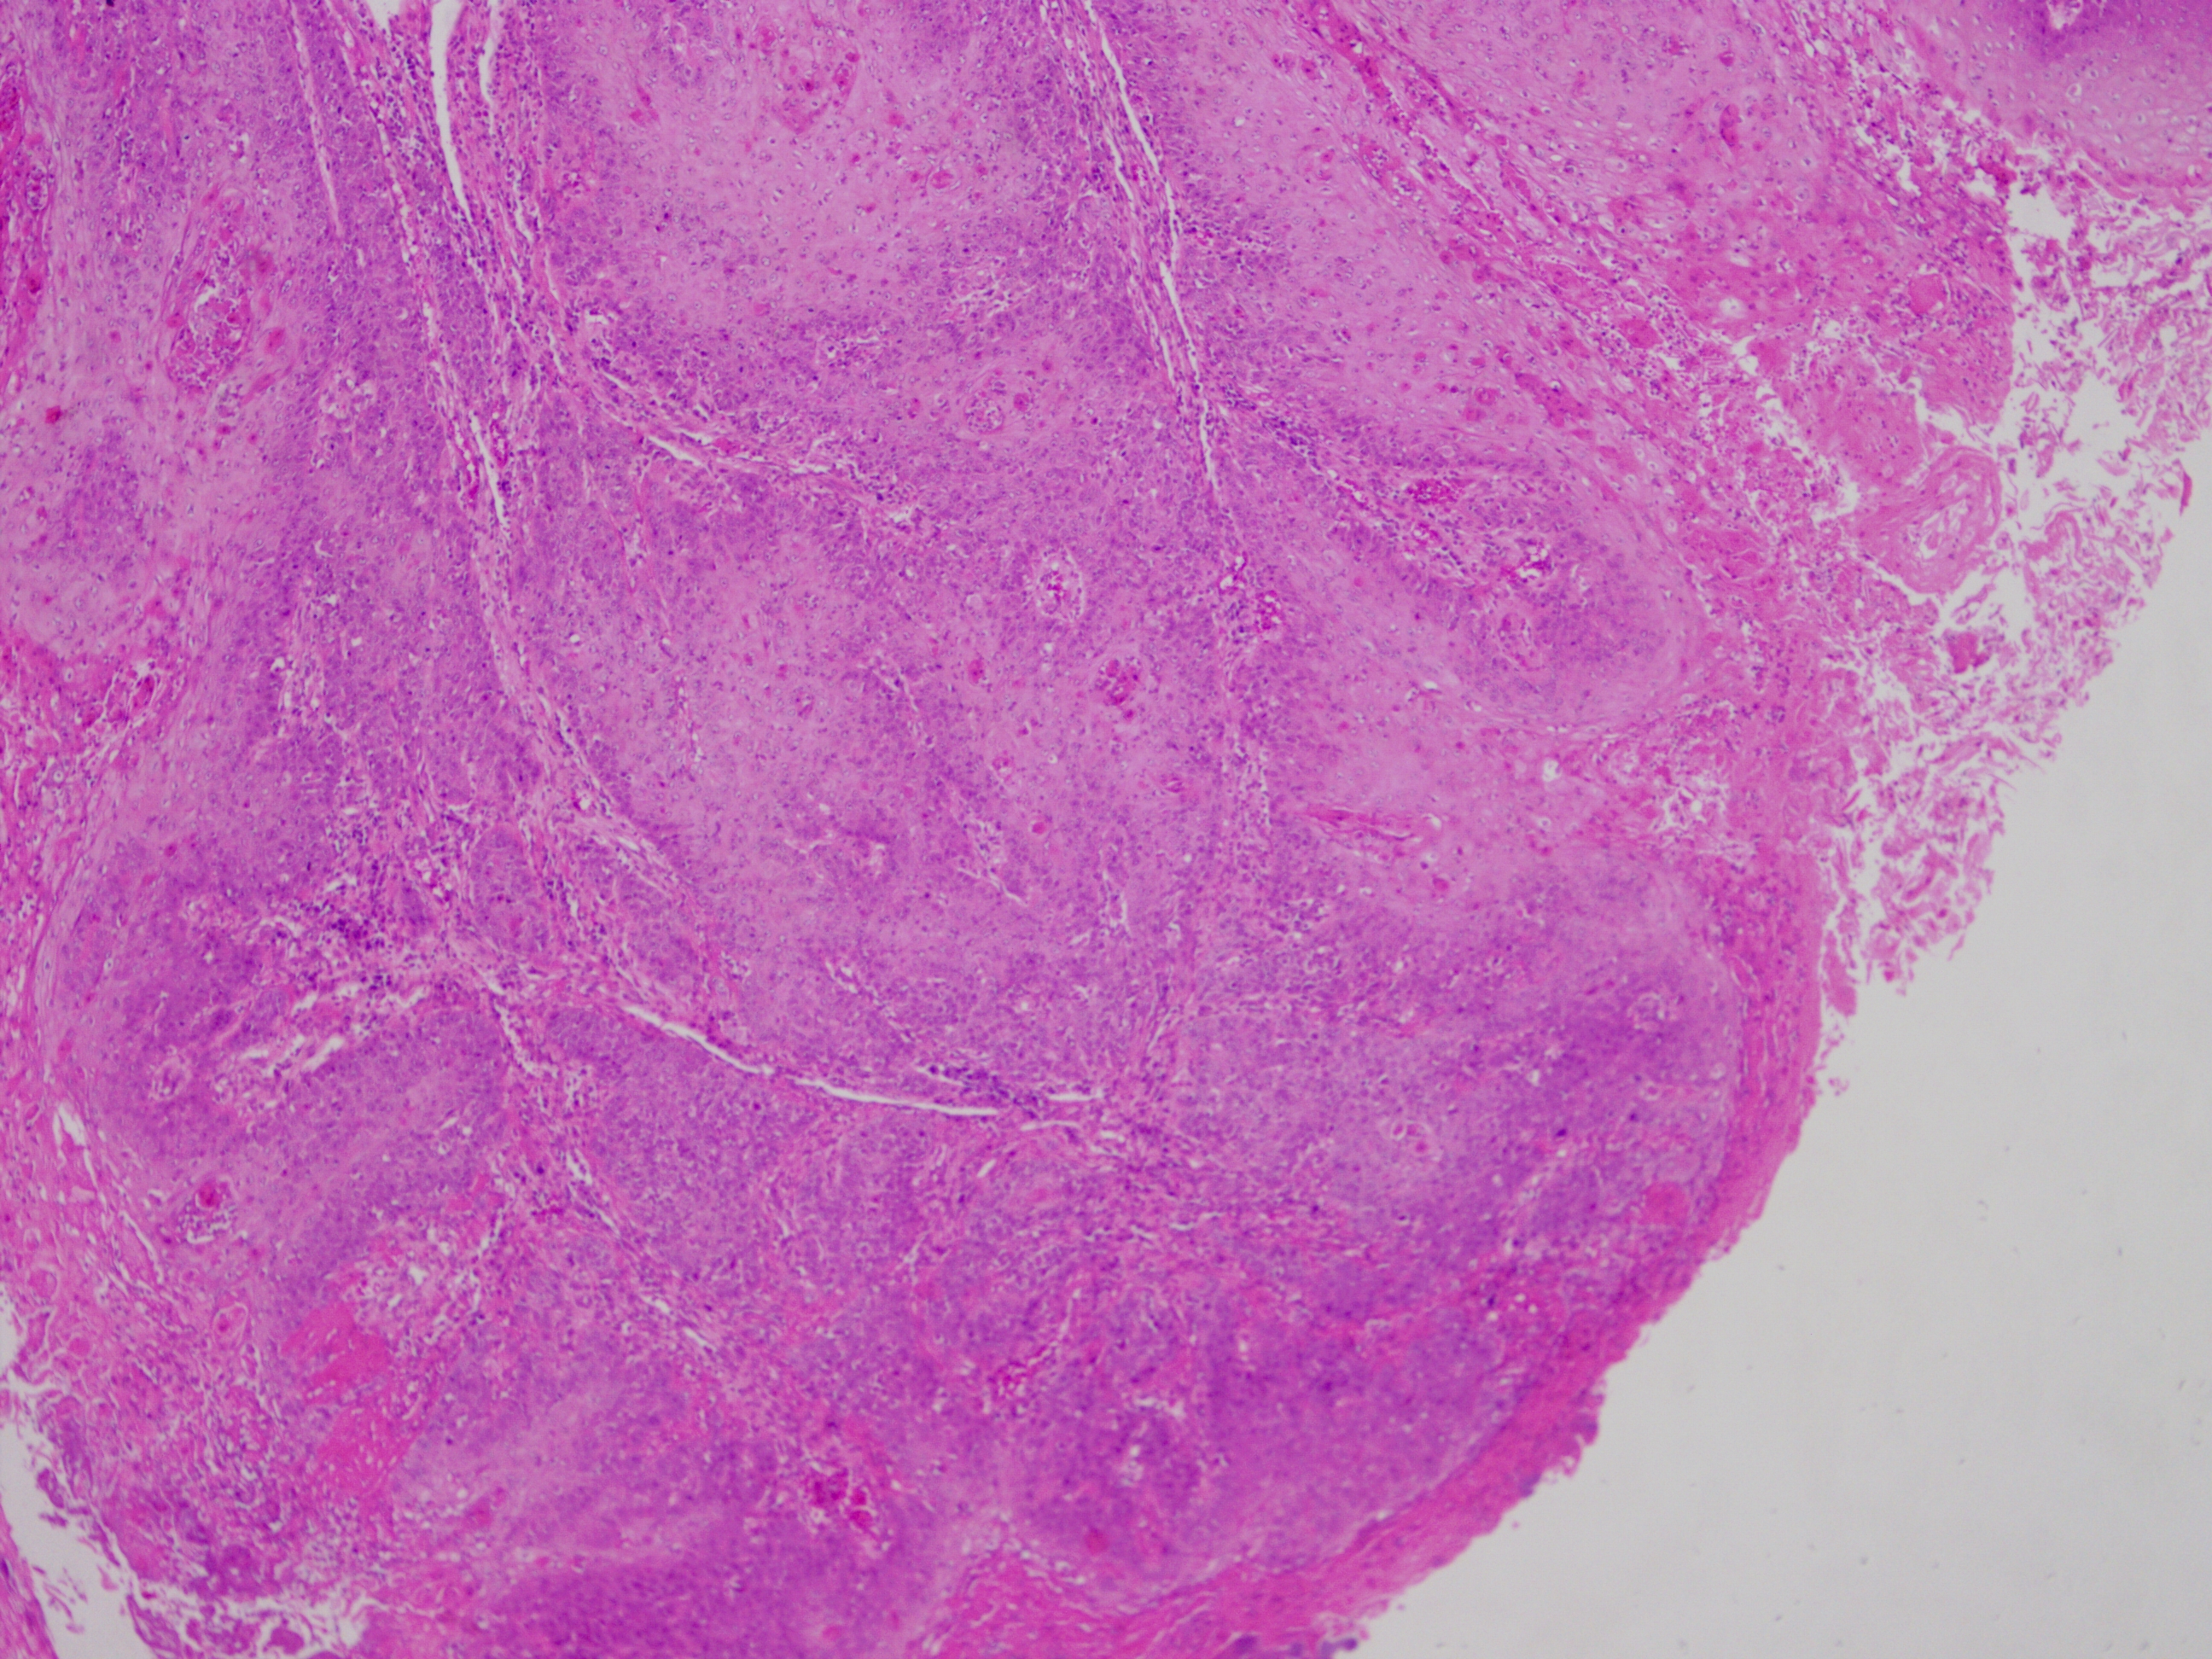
Above: original magnification ×40.
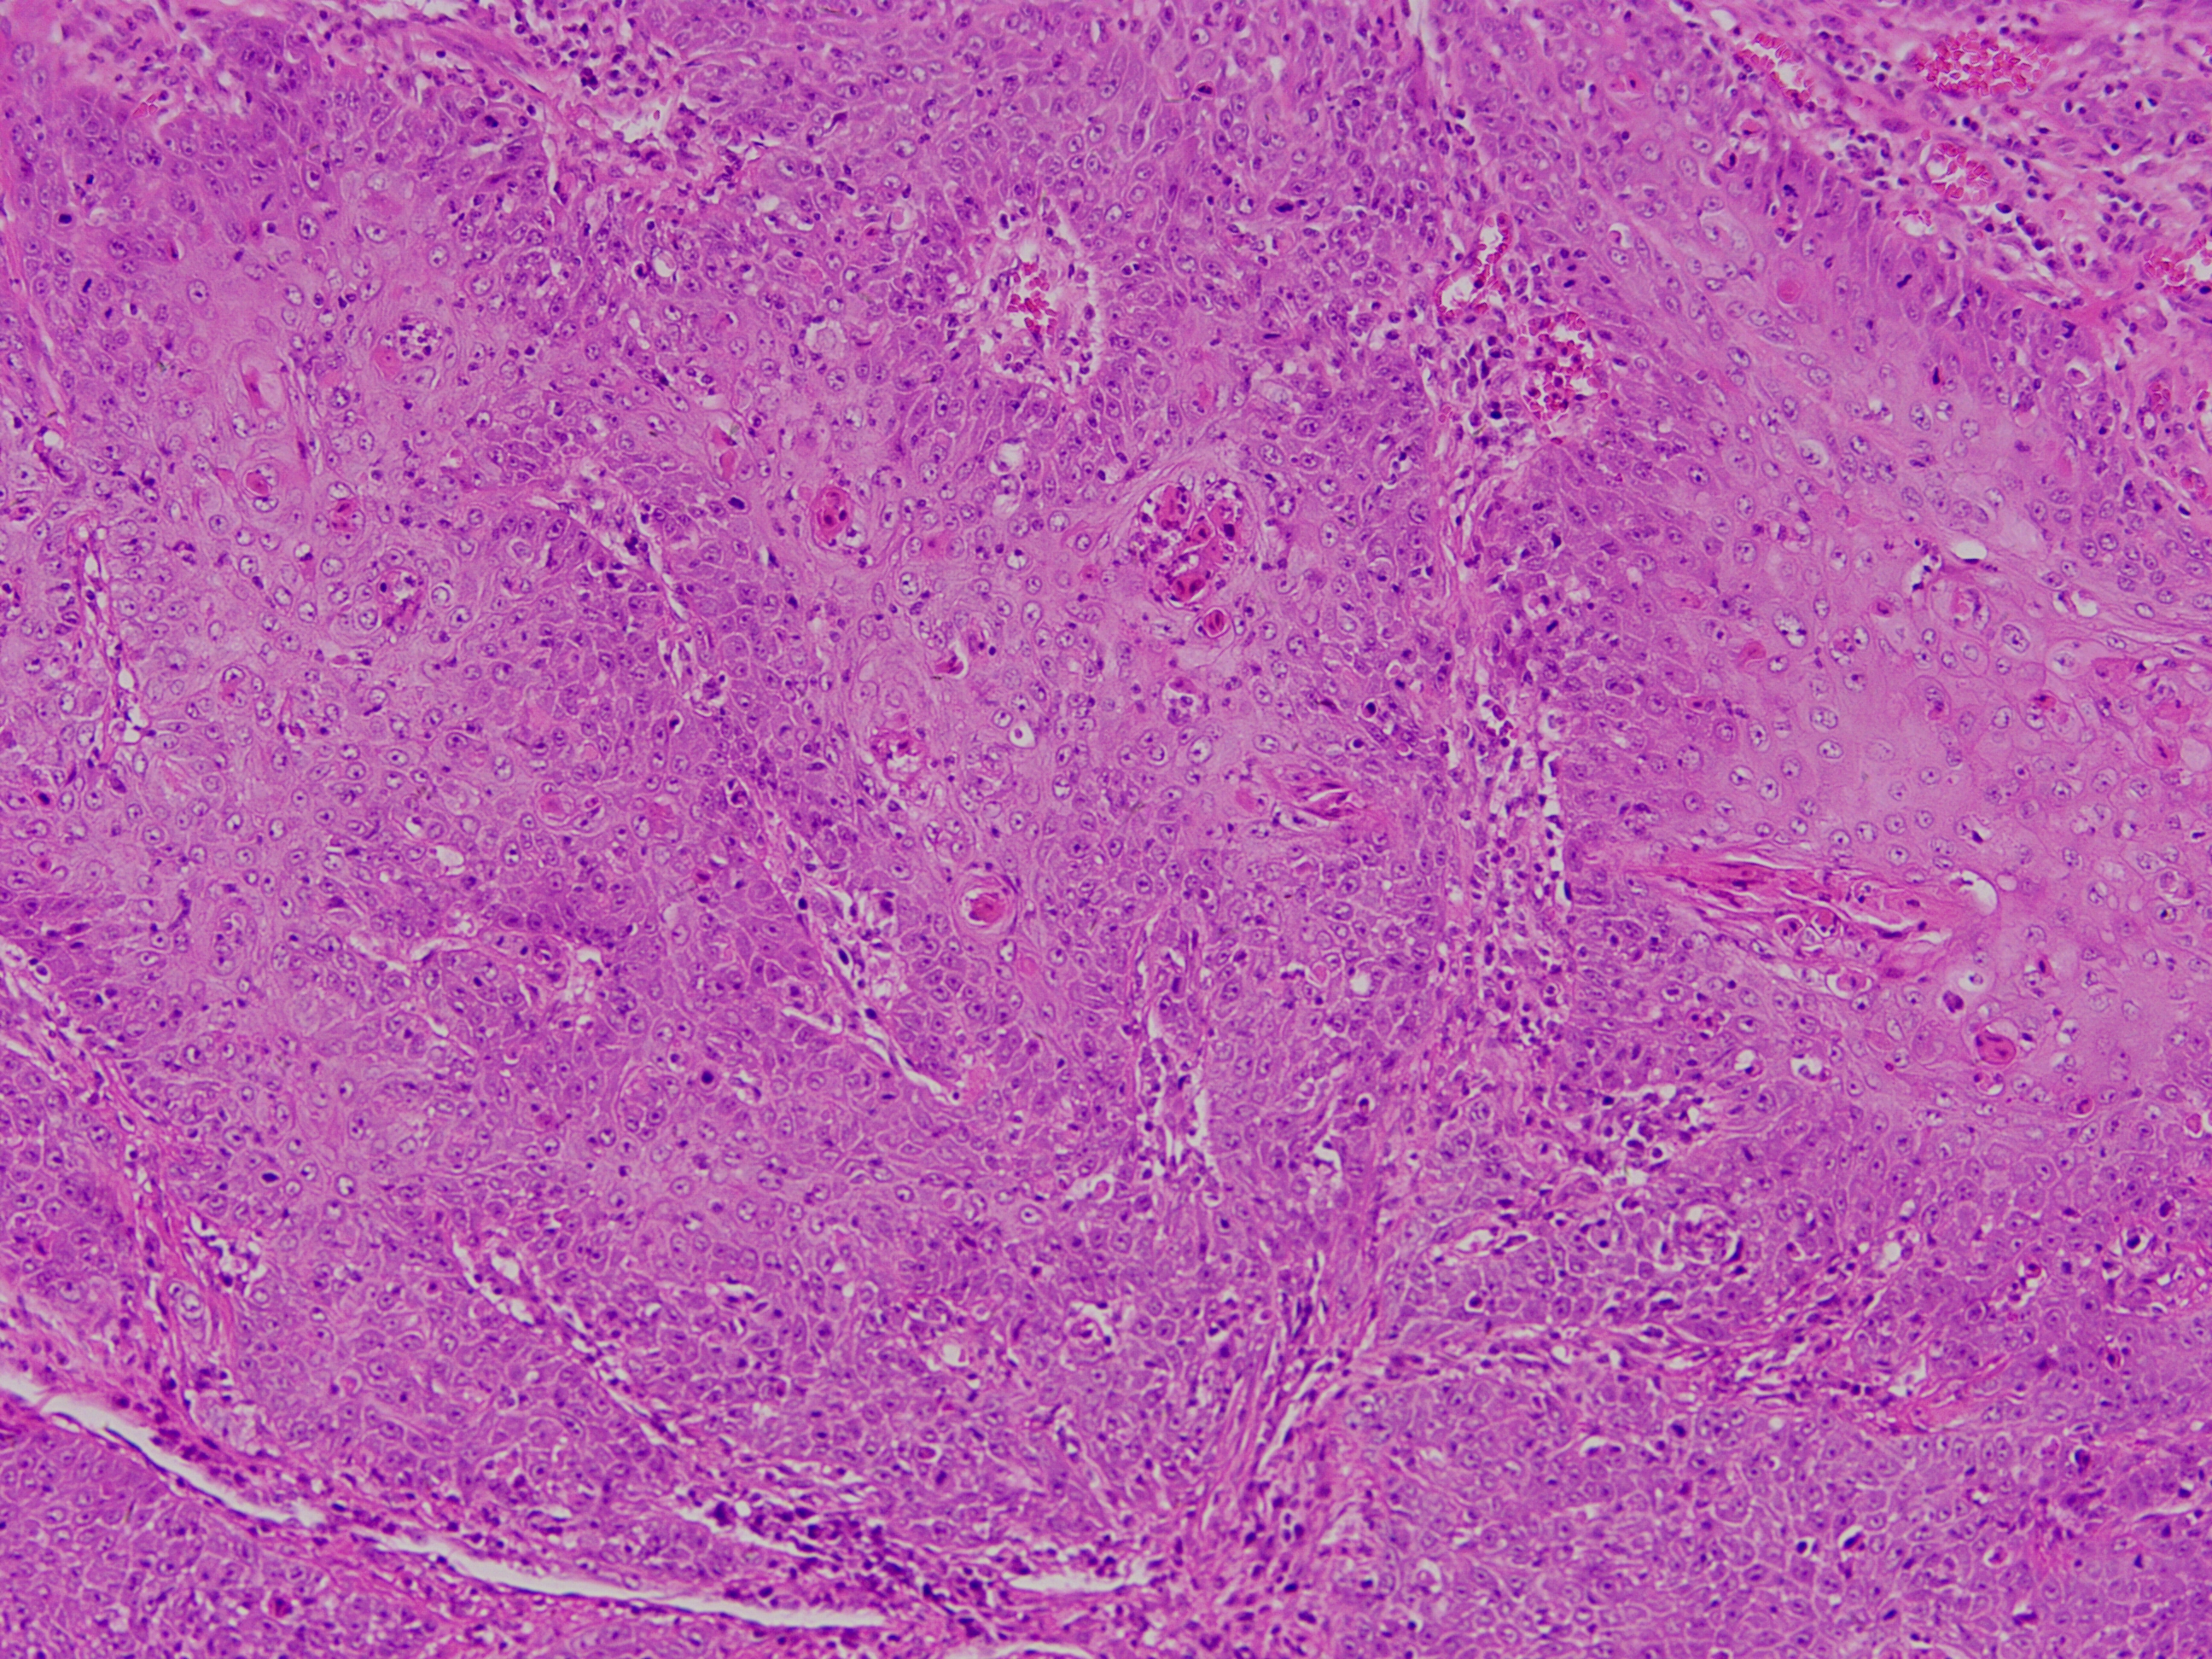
Above: original magnification ×100.
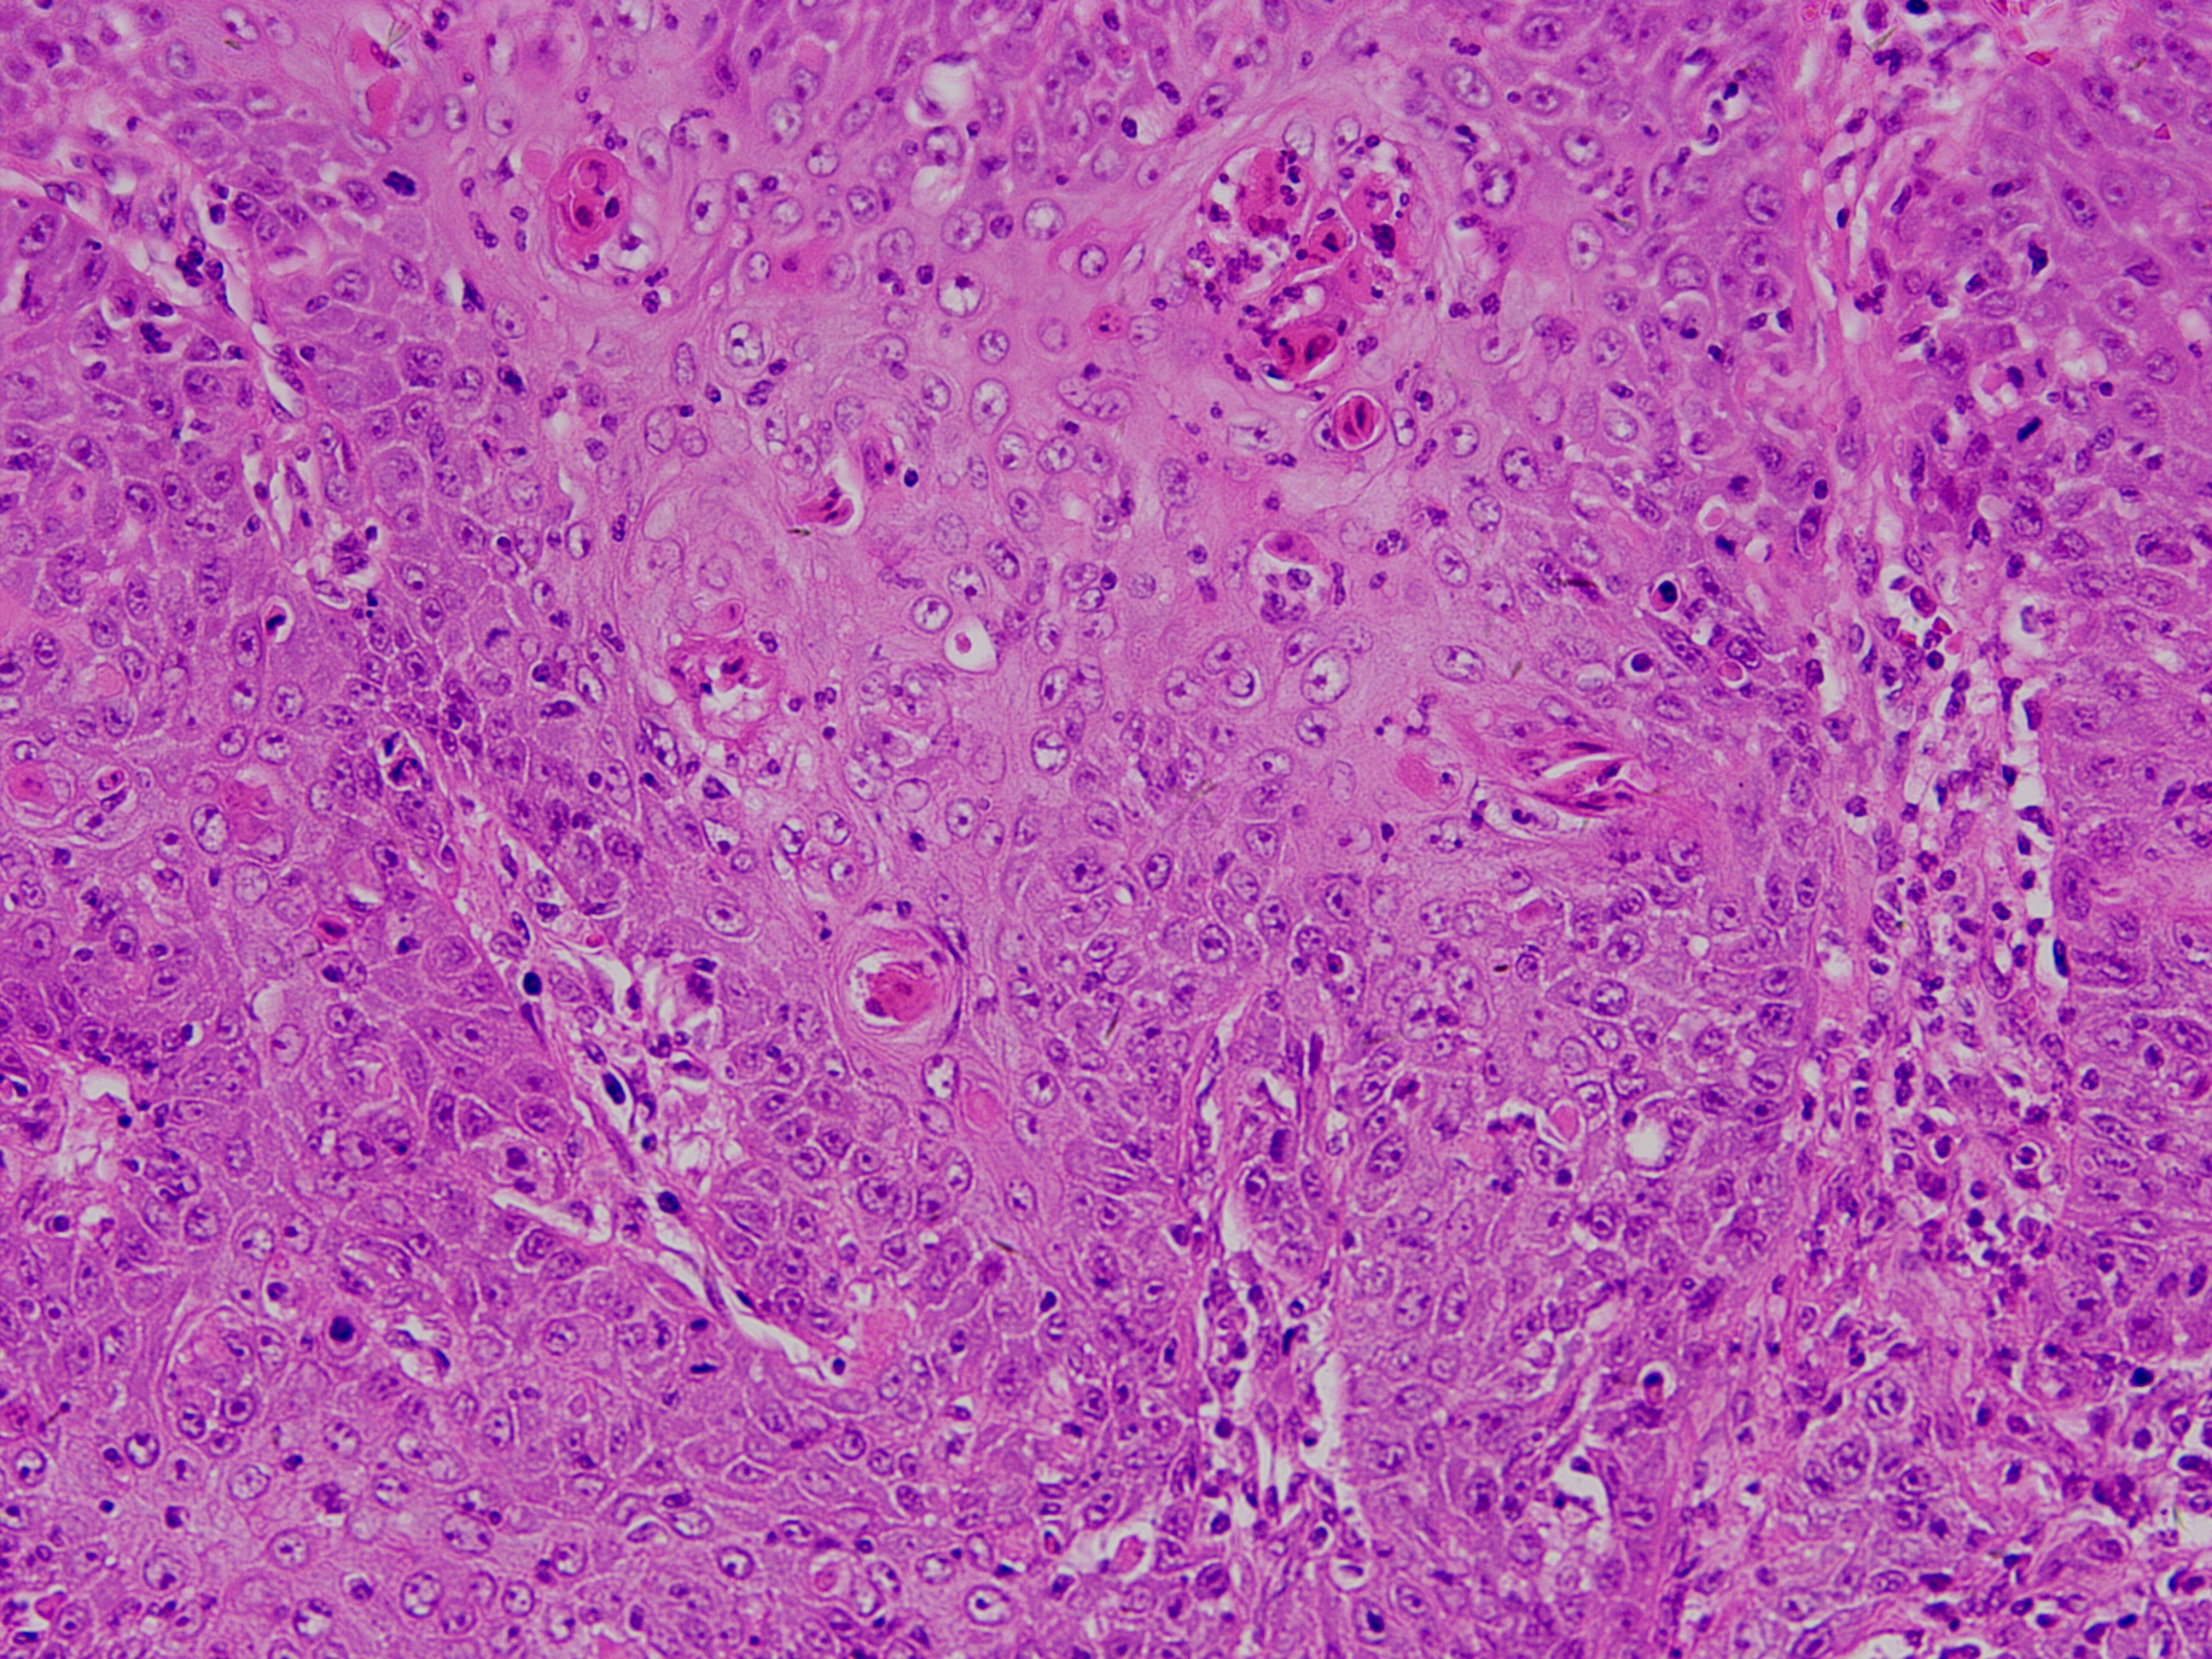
Above: original magnification ×200.
Histology of a lesion of the gingiva or jaw (H&E). The pathologist photographed the tumor core.
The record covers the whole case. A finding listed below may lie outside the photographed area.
The diagnosis is moderately differentiated squamous cell carcinoma (G2). There is no record of perineural invasion, vascular invasion or lymph node metastasis. The surgical margin was clear of tumor.